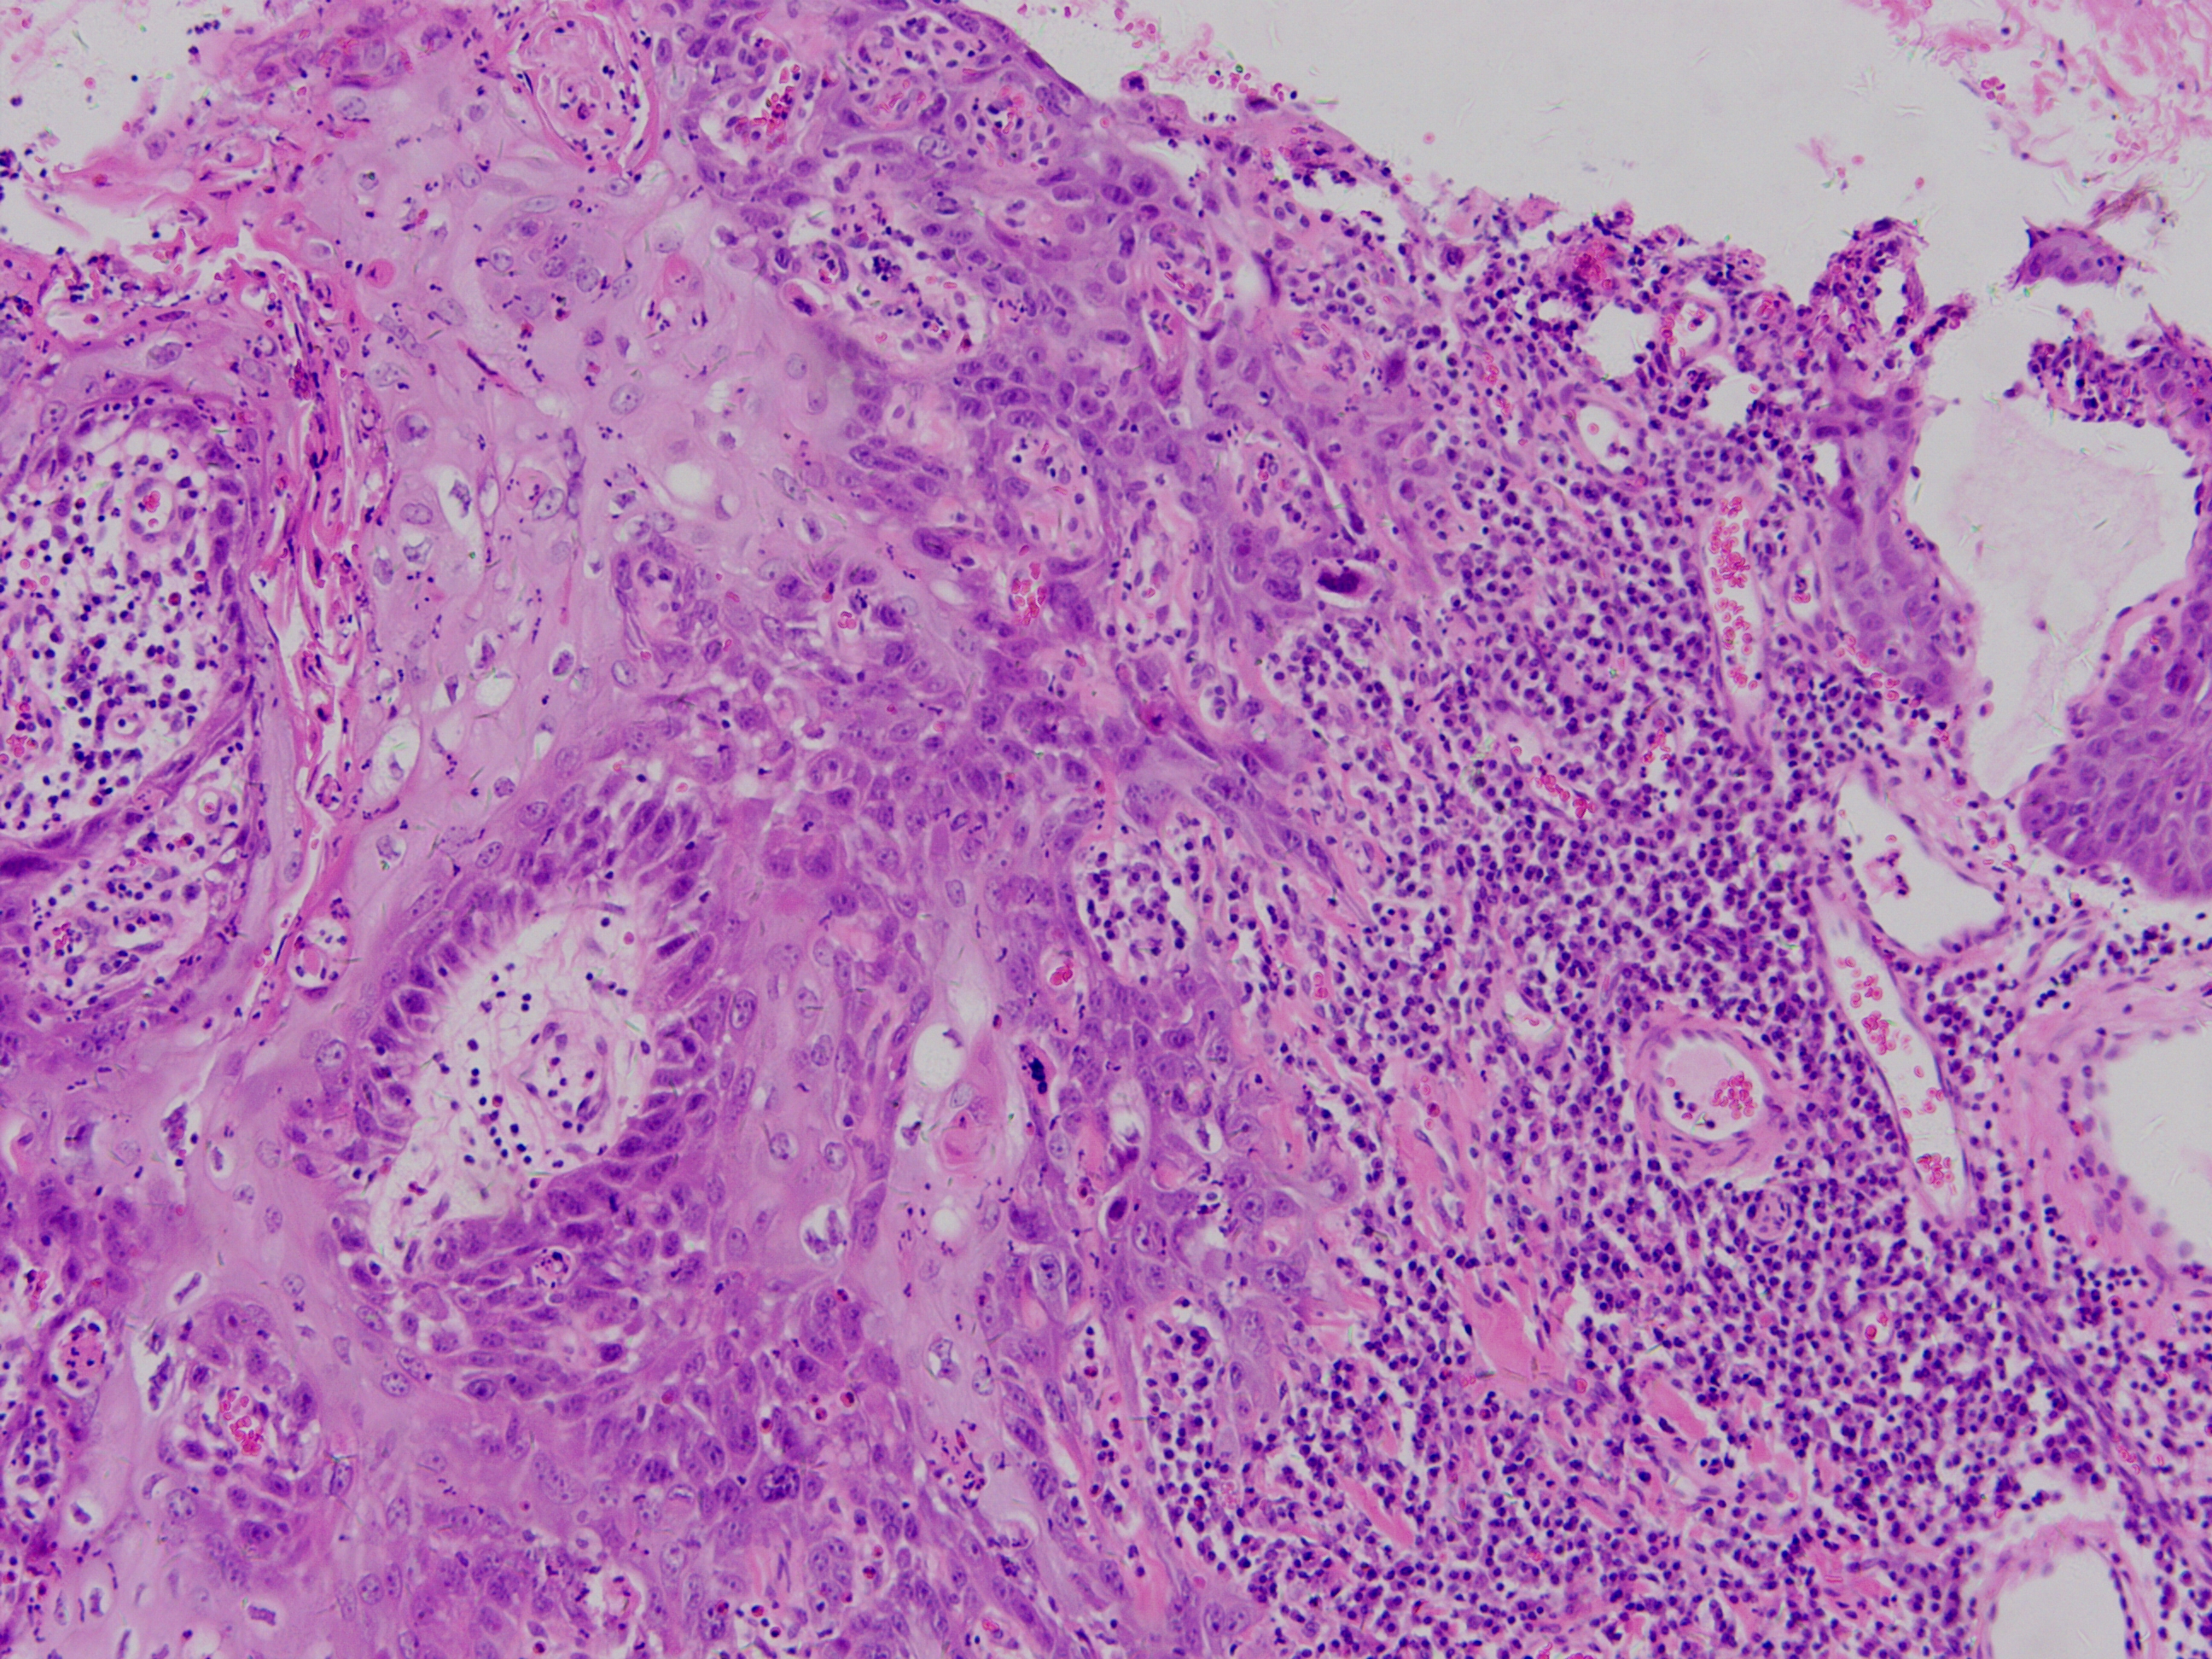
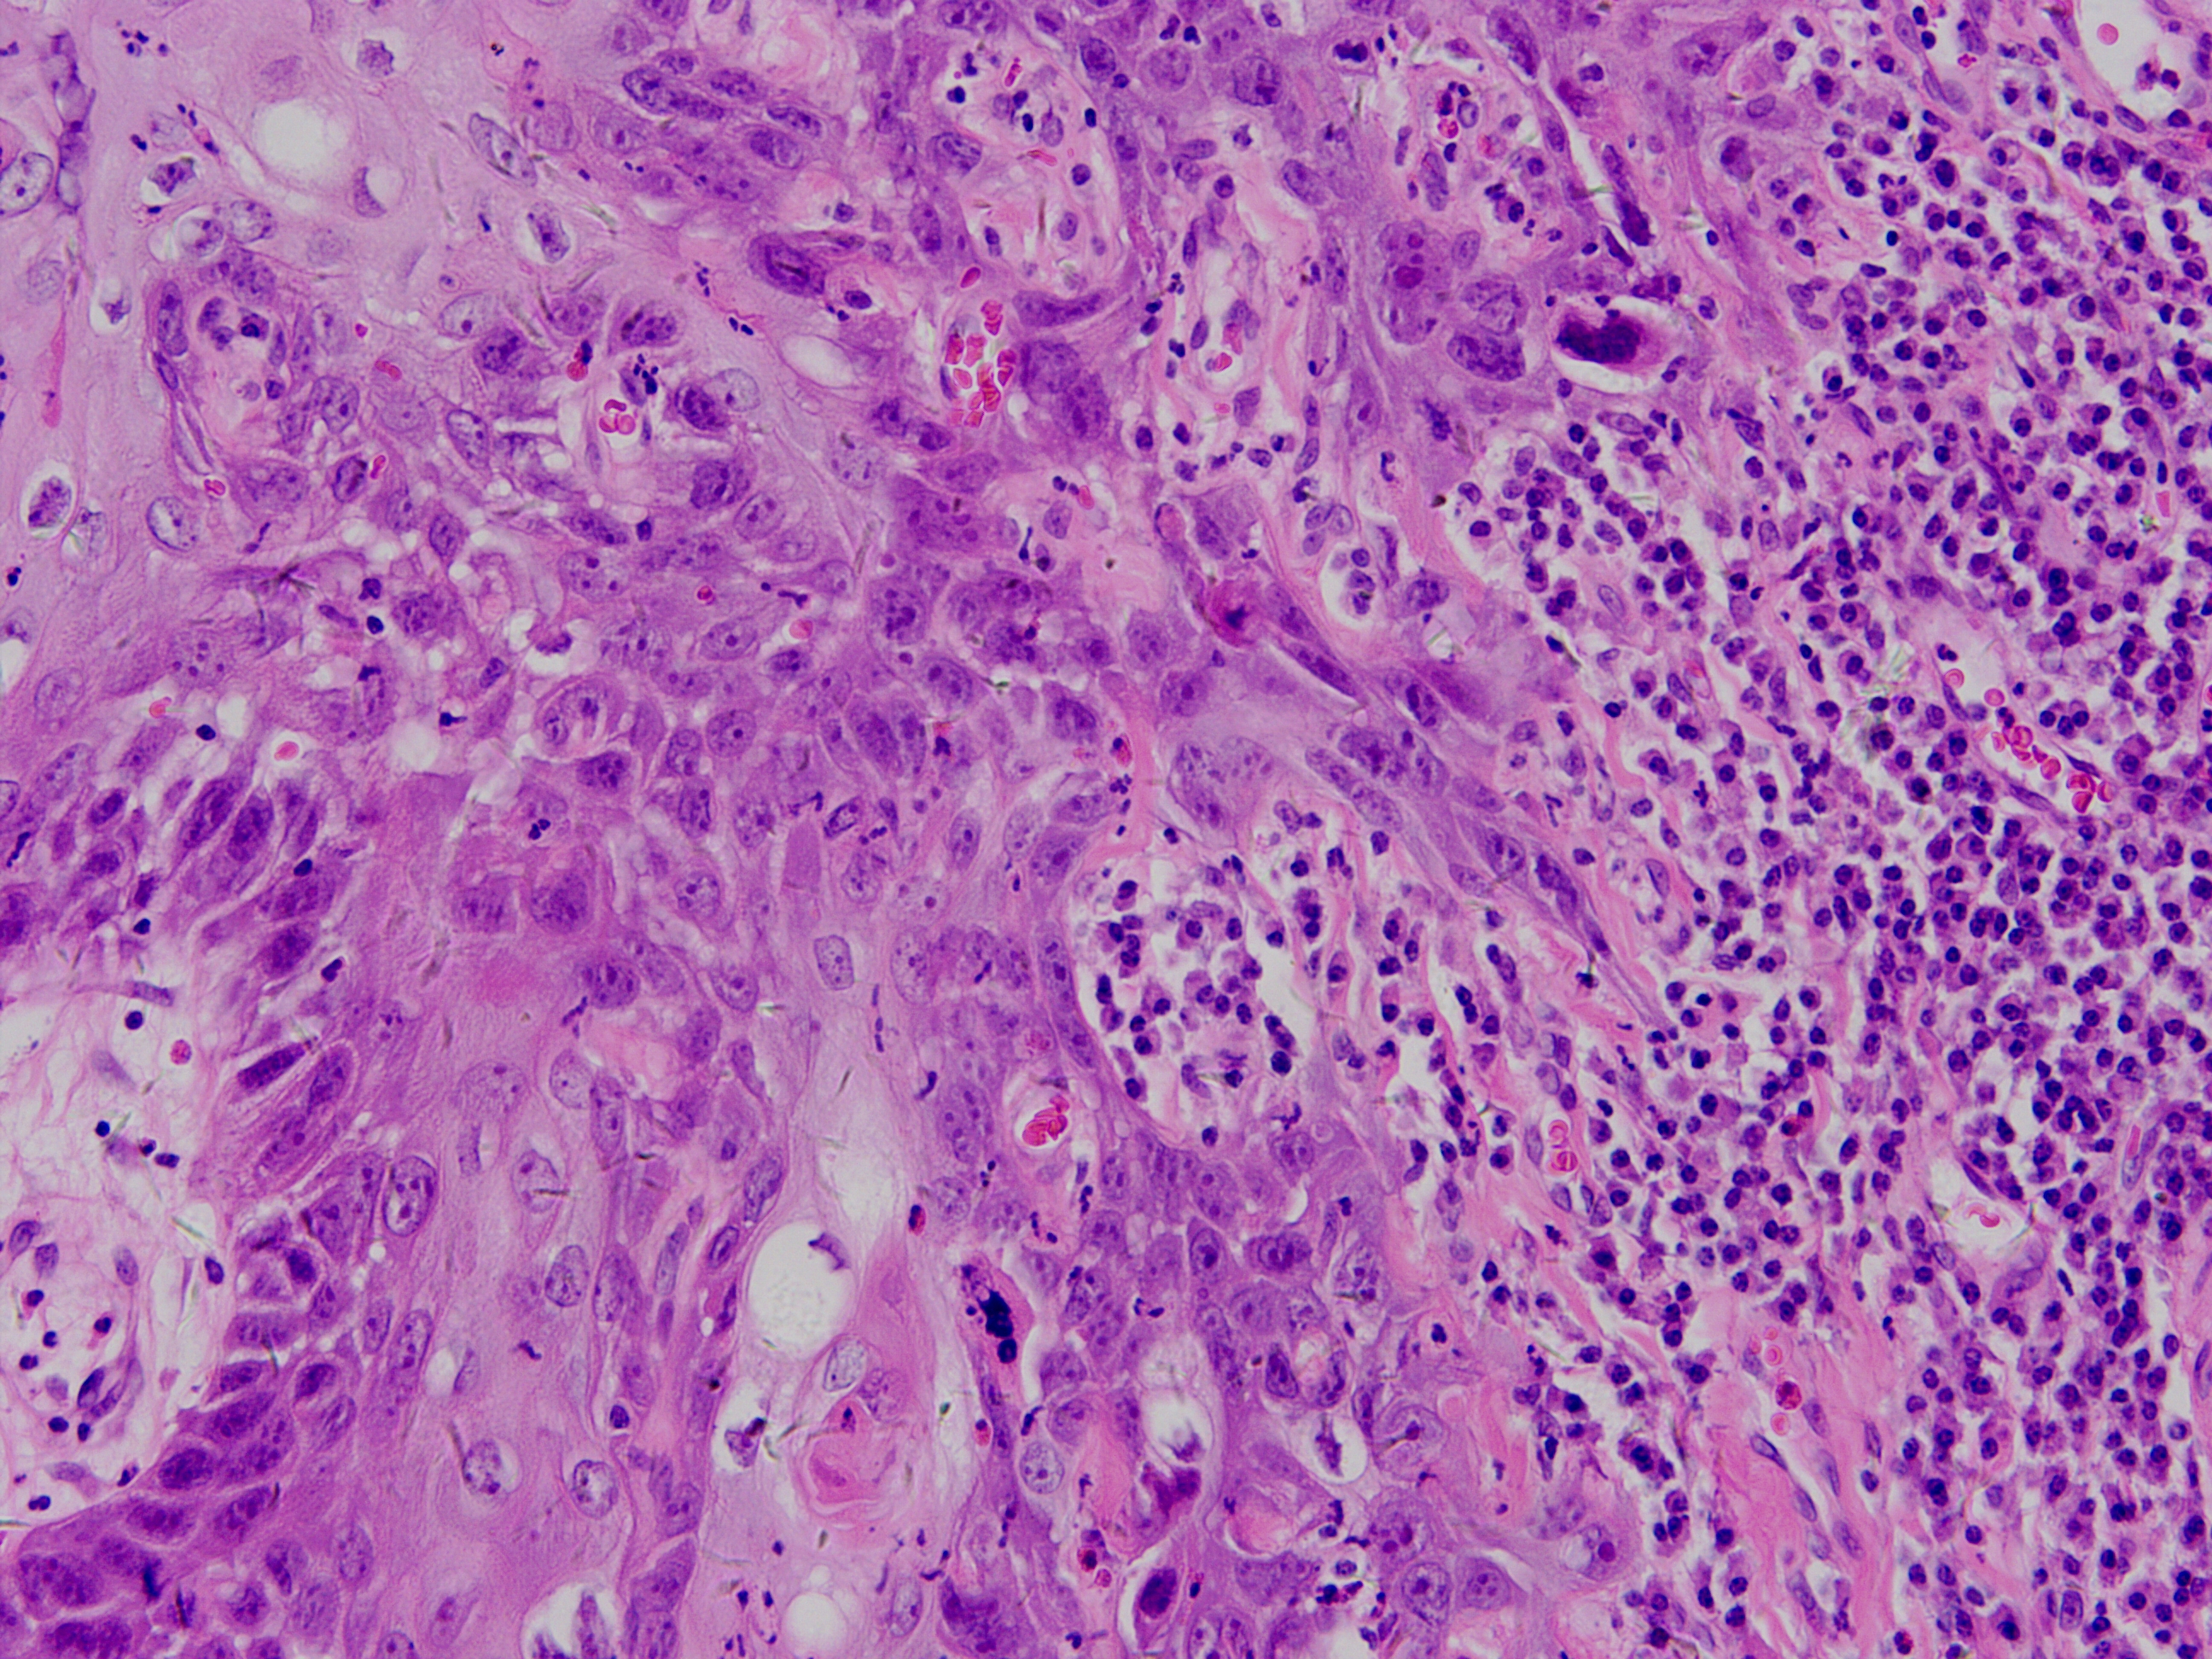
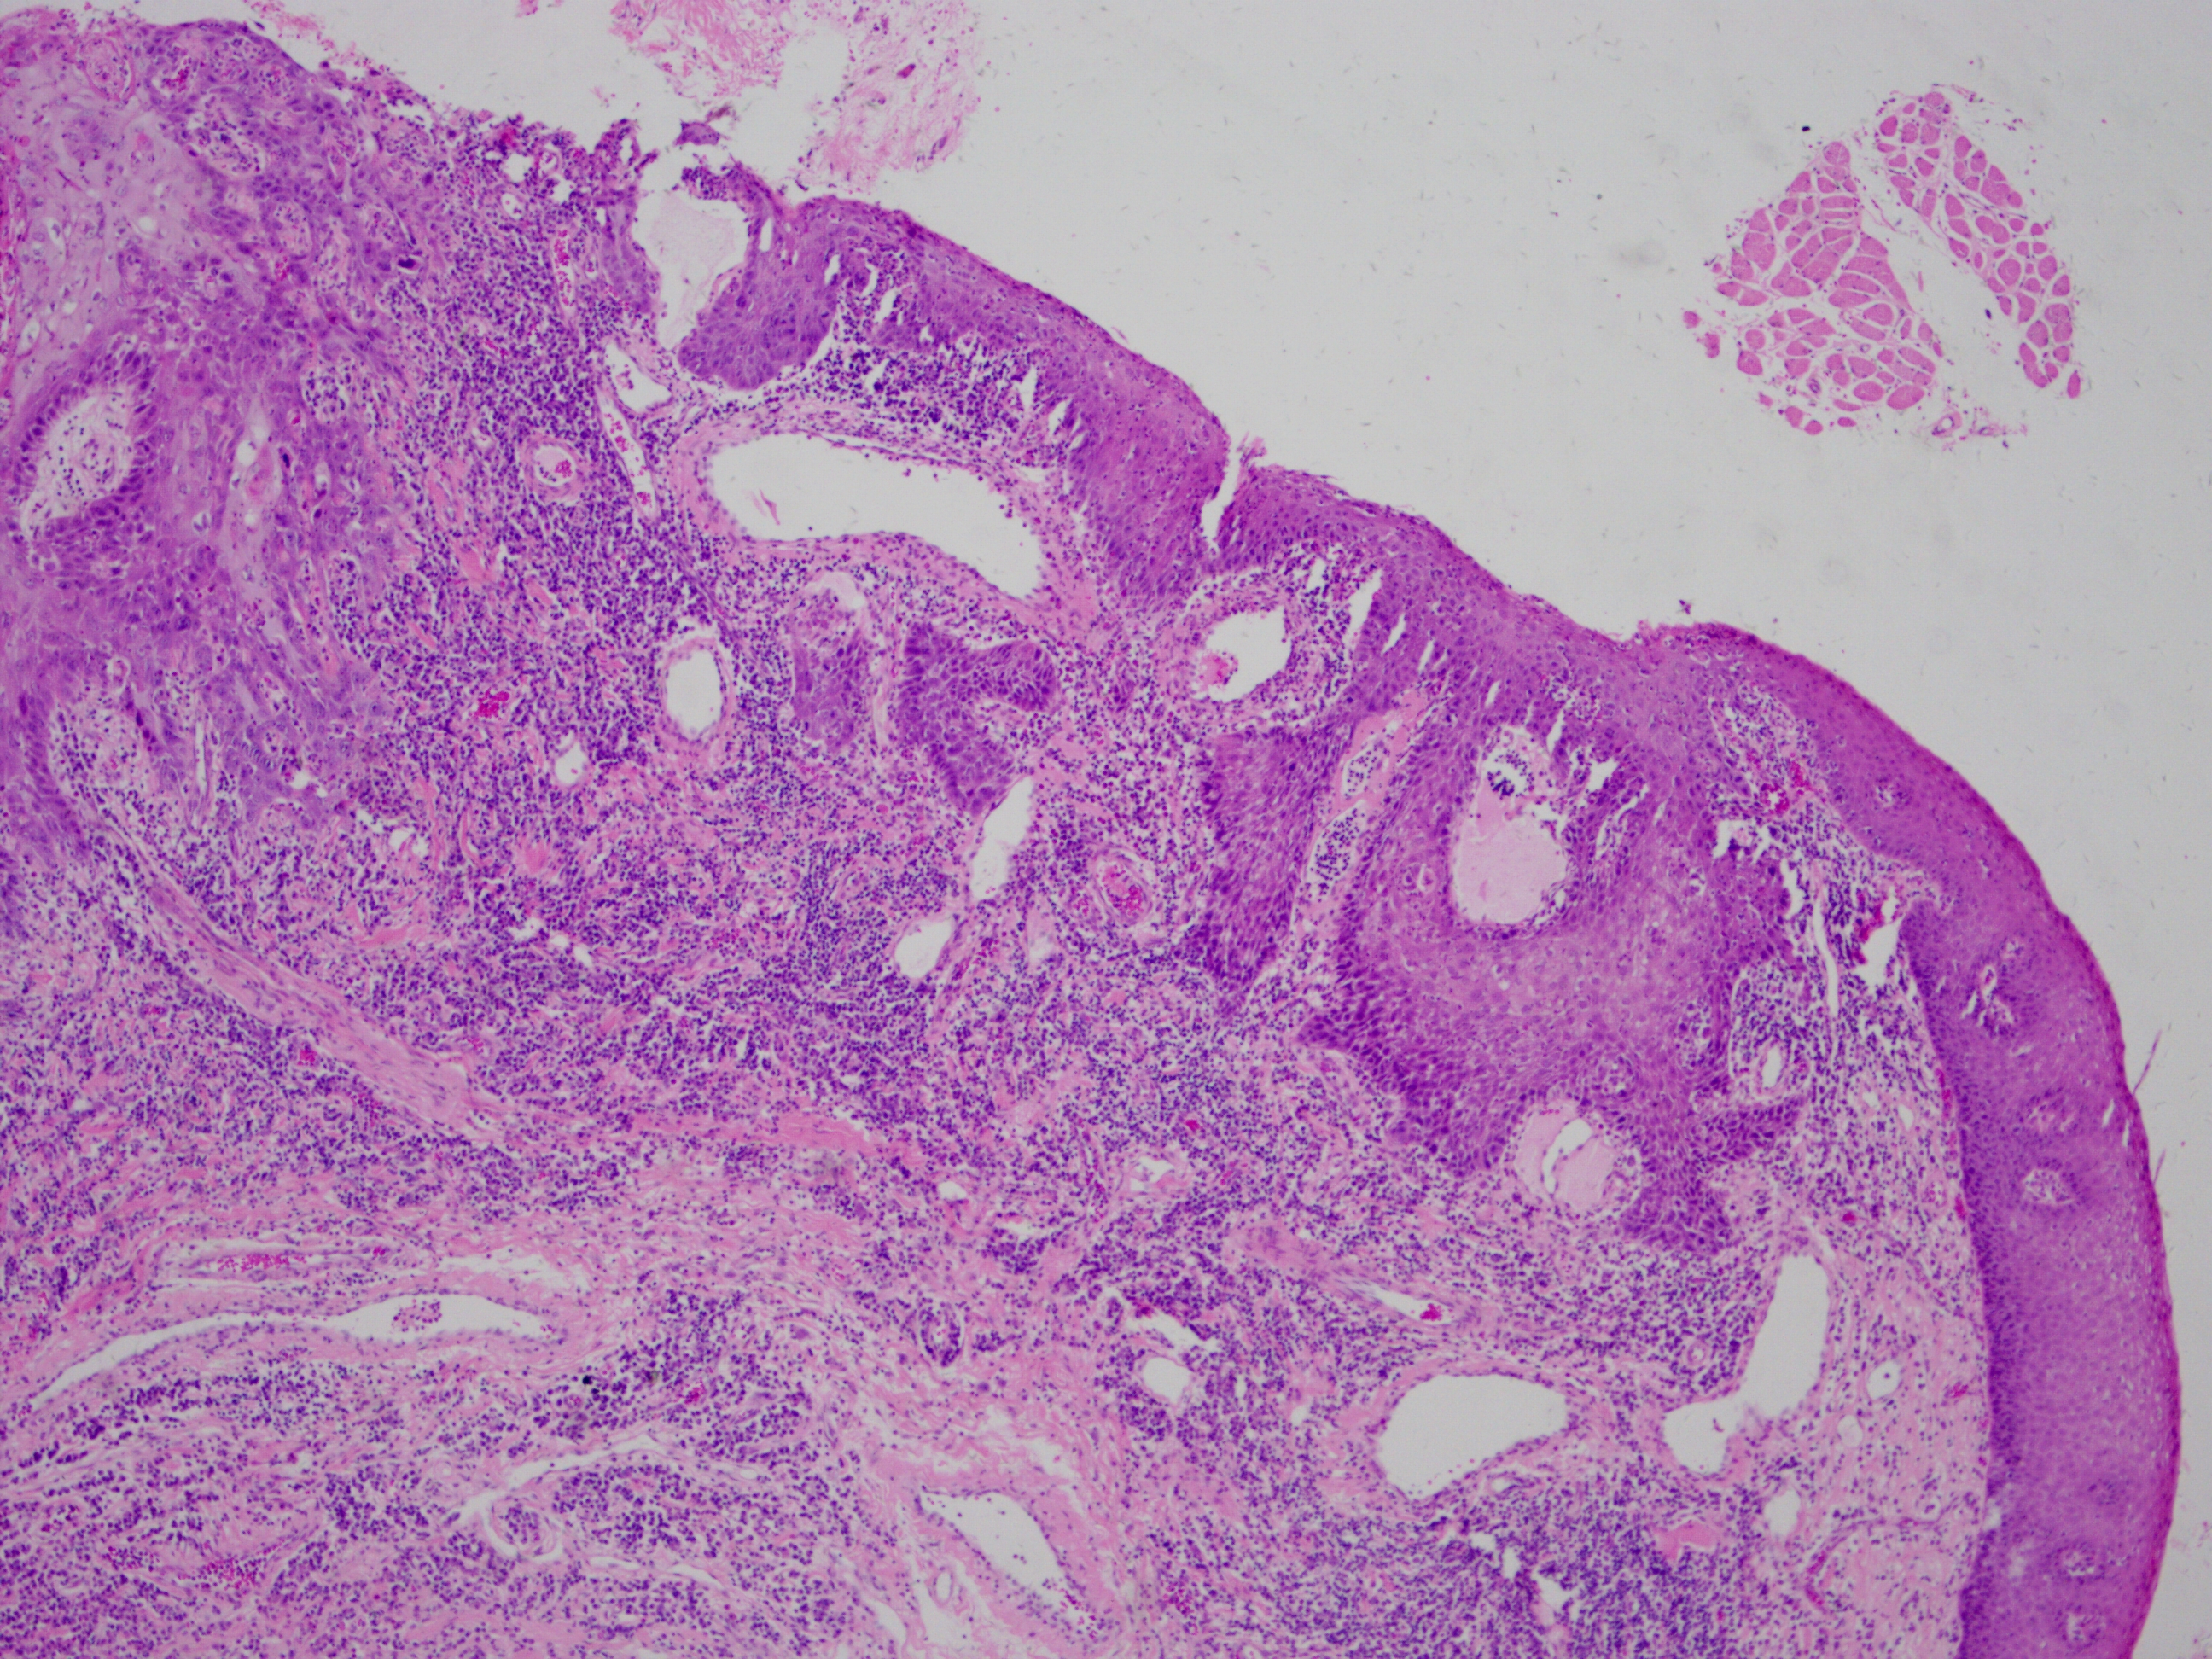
Paraffin section from the inner cheek, H&E: three views of one area from the lesion with objectives of 10×, 20× and 4×, in that order.
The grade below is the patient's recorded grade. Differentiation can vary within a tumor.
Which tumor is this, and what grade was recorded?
Oral squamous cell carcinoma, moderately differentiated.